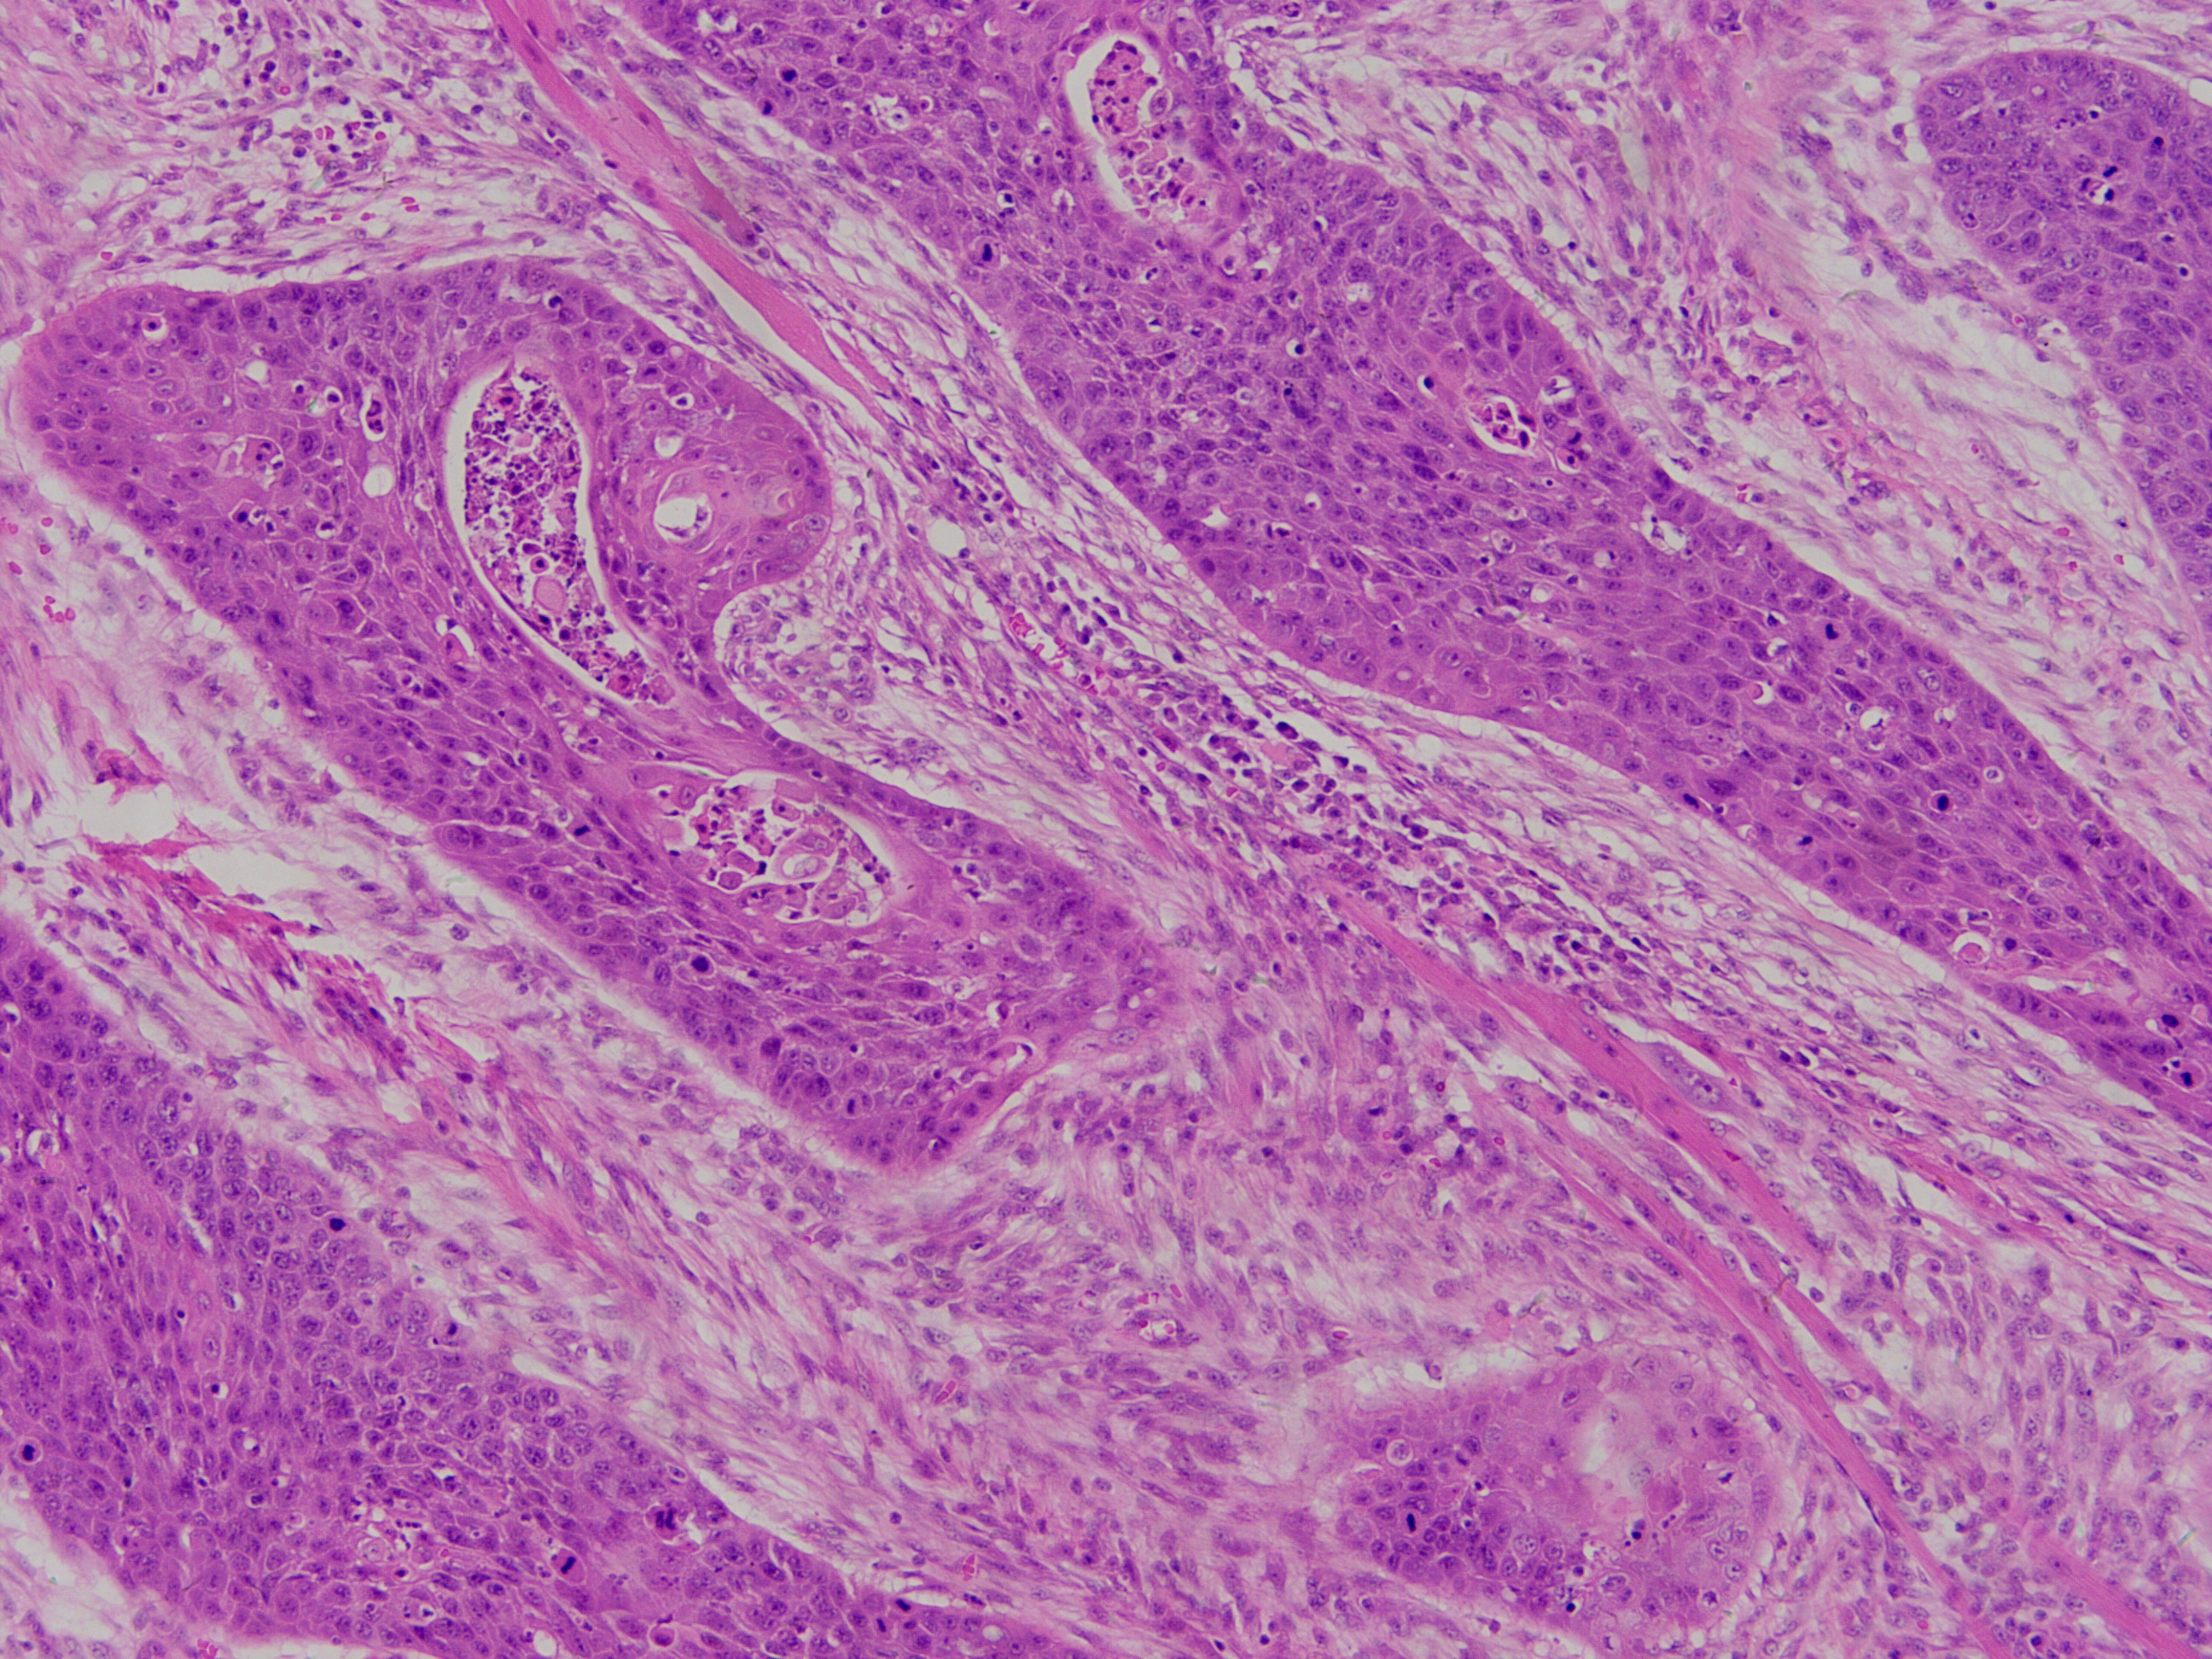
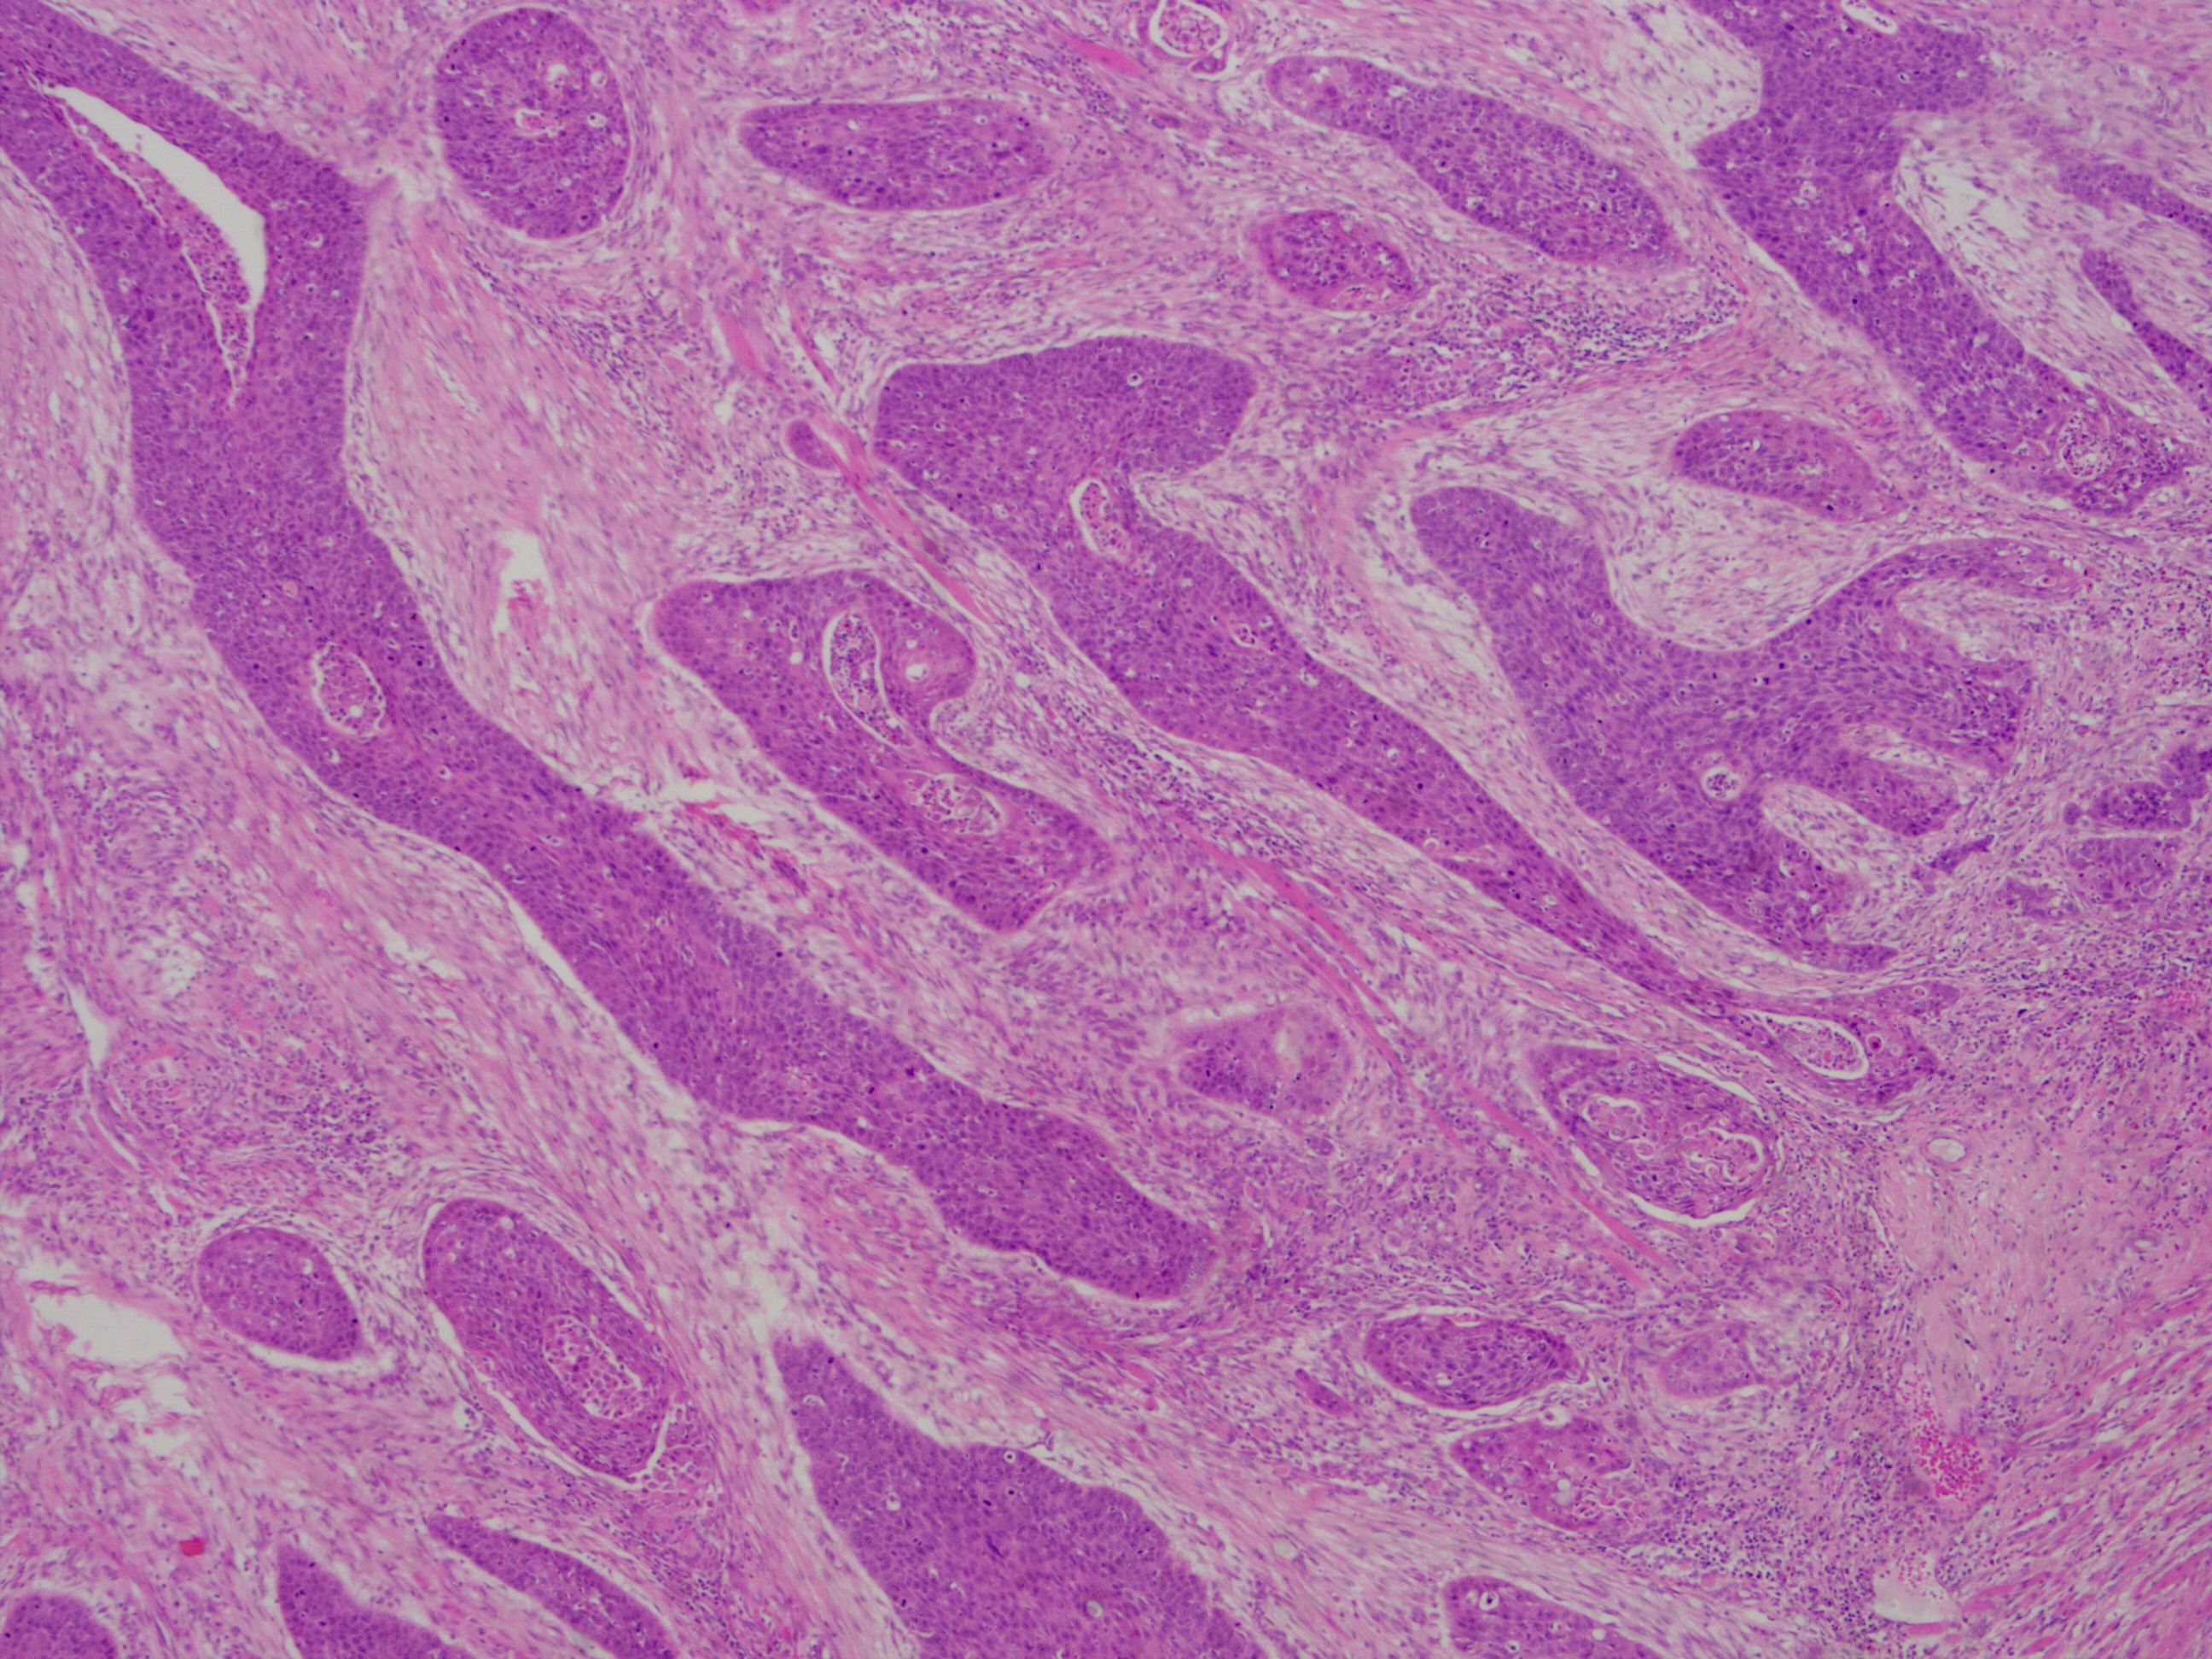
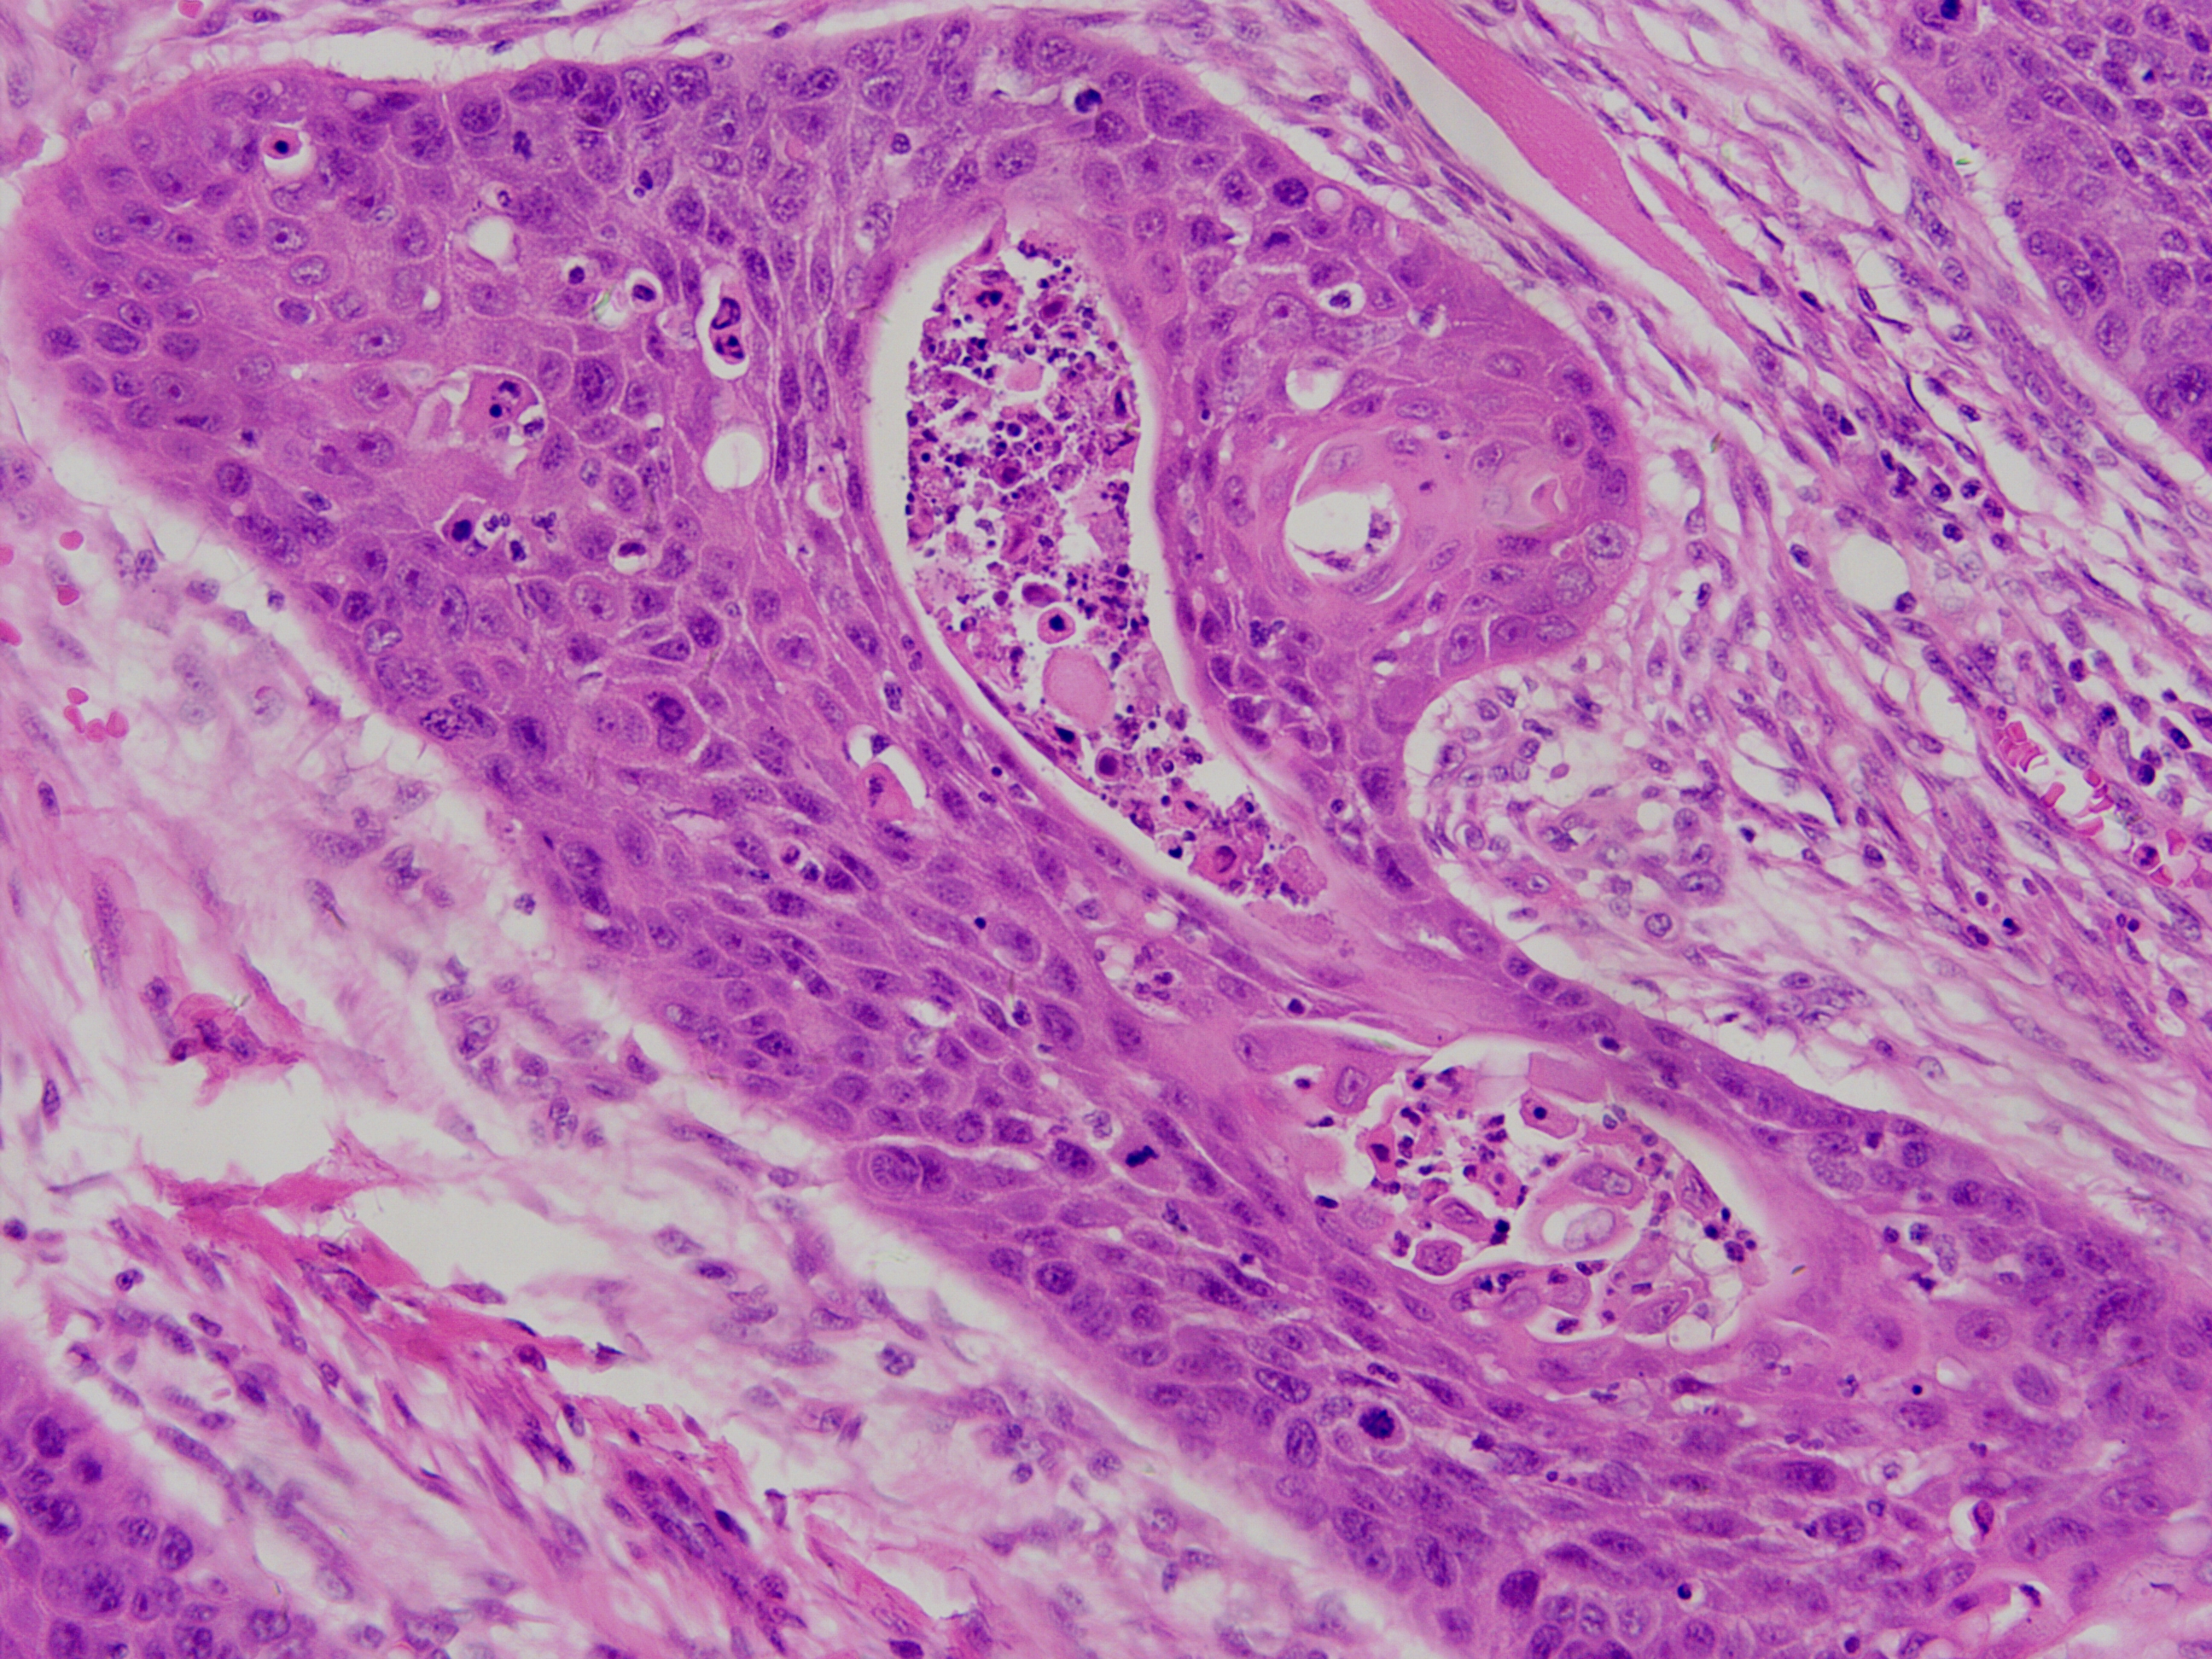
H&E-stained tissue from a patient who had surgery for a lesion of the tongue. The photos show the central part of the tumor at total magnifications of 100×, 40× and 200×, in that order.
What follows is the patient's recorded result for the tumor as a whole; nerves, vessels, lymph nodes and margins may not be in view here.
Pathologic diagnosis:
Squamous cell carcinoma (SCC), moderately differentiated.
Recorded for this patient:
The record notes metastasis to head and neck lymph nodes. There is no record of perineural invasion or vascular invasion. The resection margin was clear of tumor.